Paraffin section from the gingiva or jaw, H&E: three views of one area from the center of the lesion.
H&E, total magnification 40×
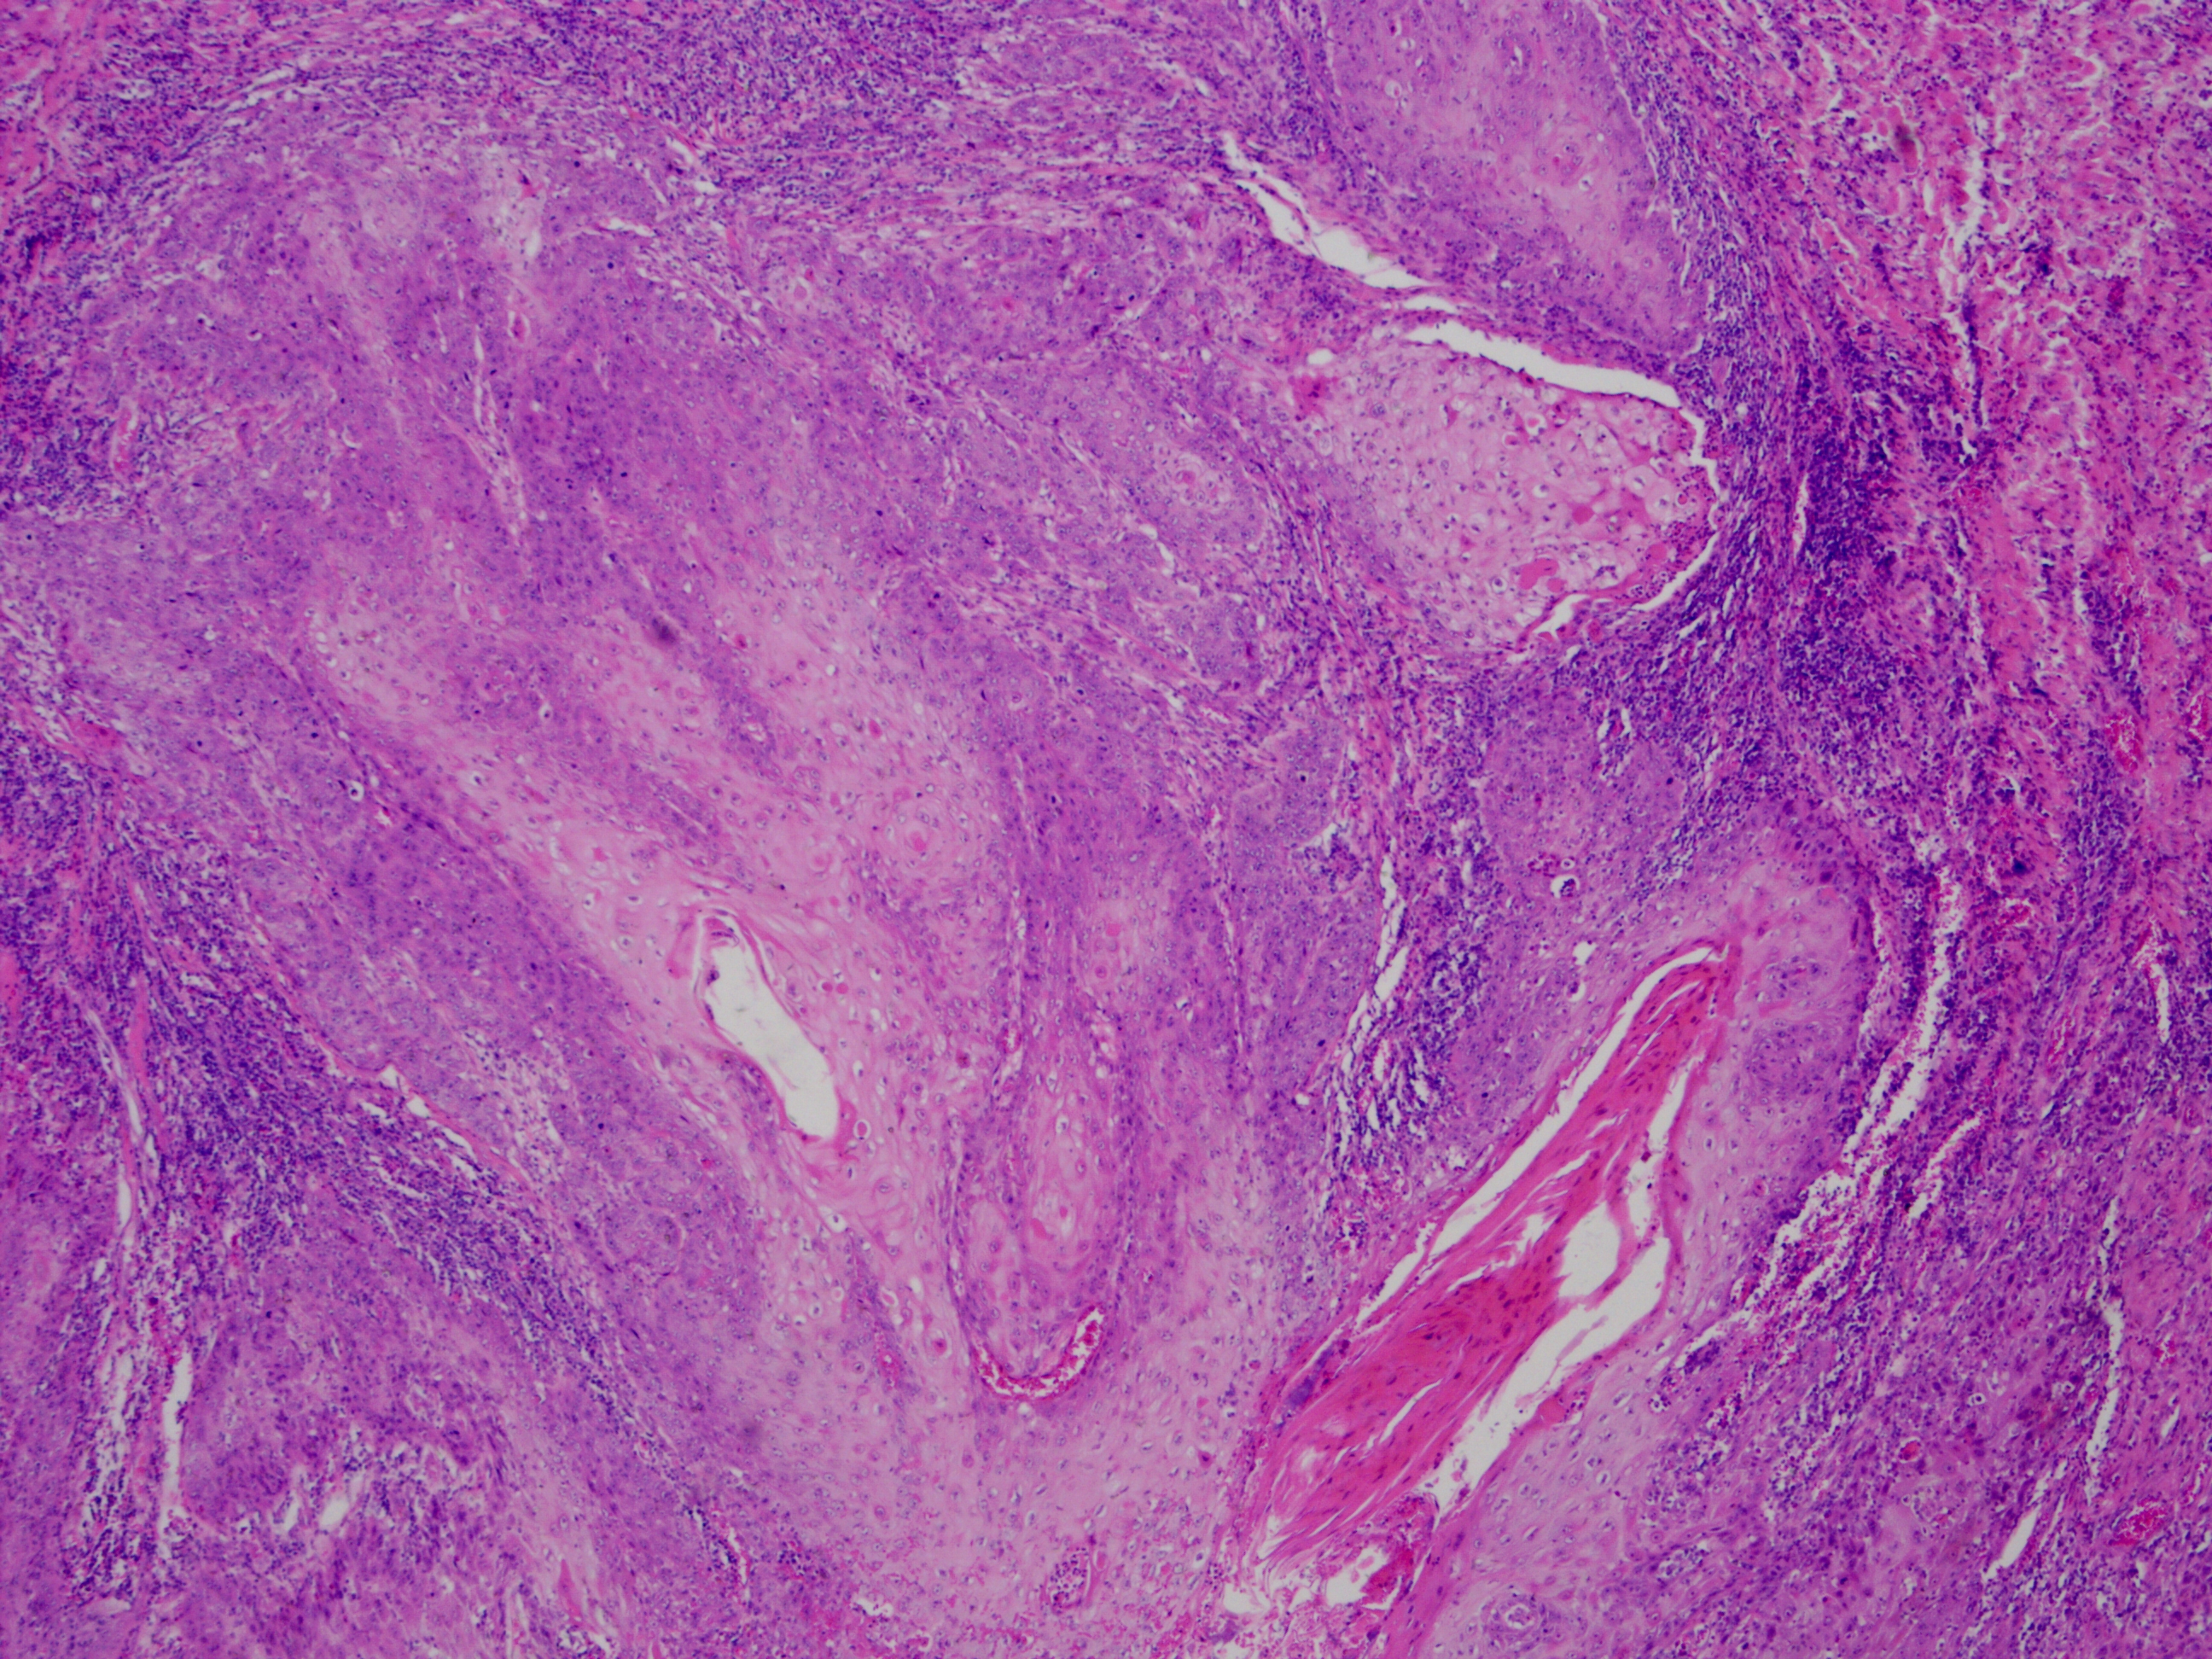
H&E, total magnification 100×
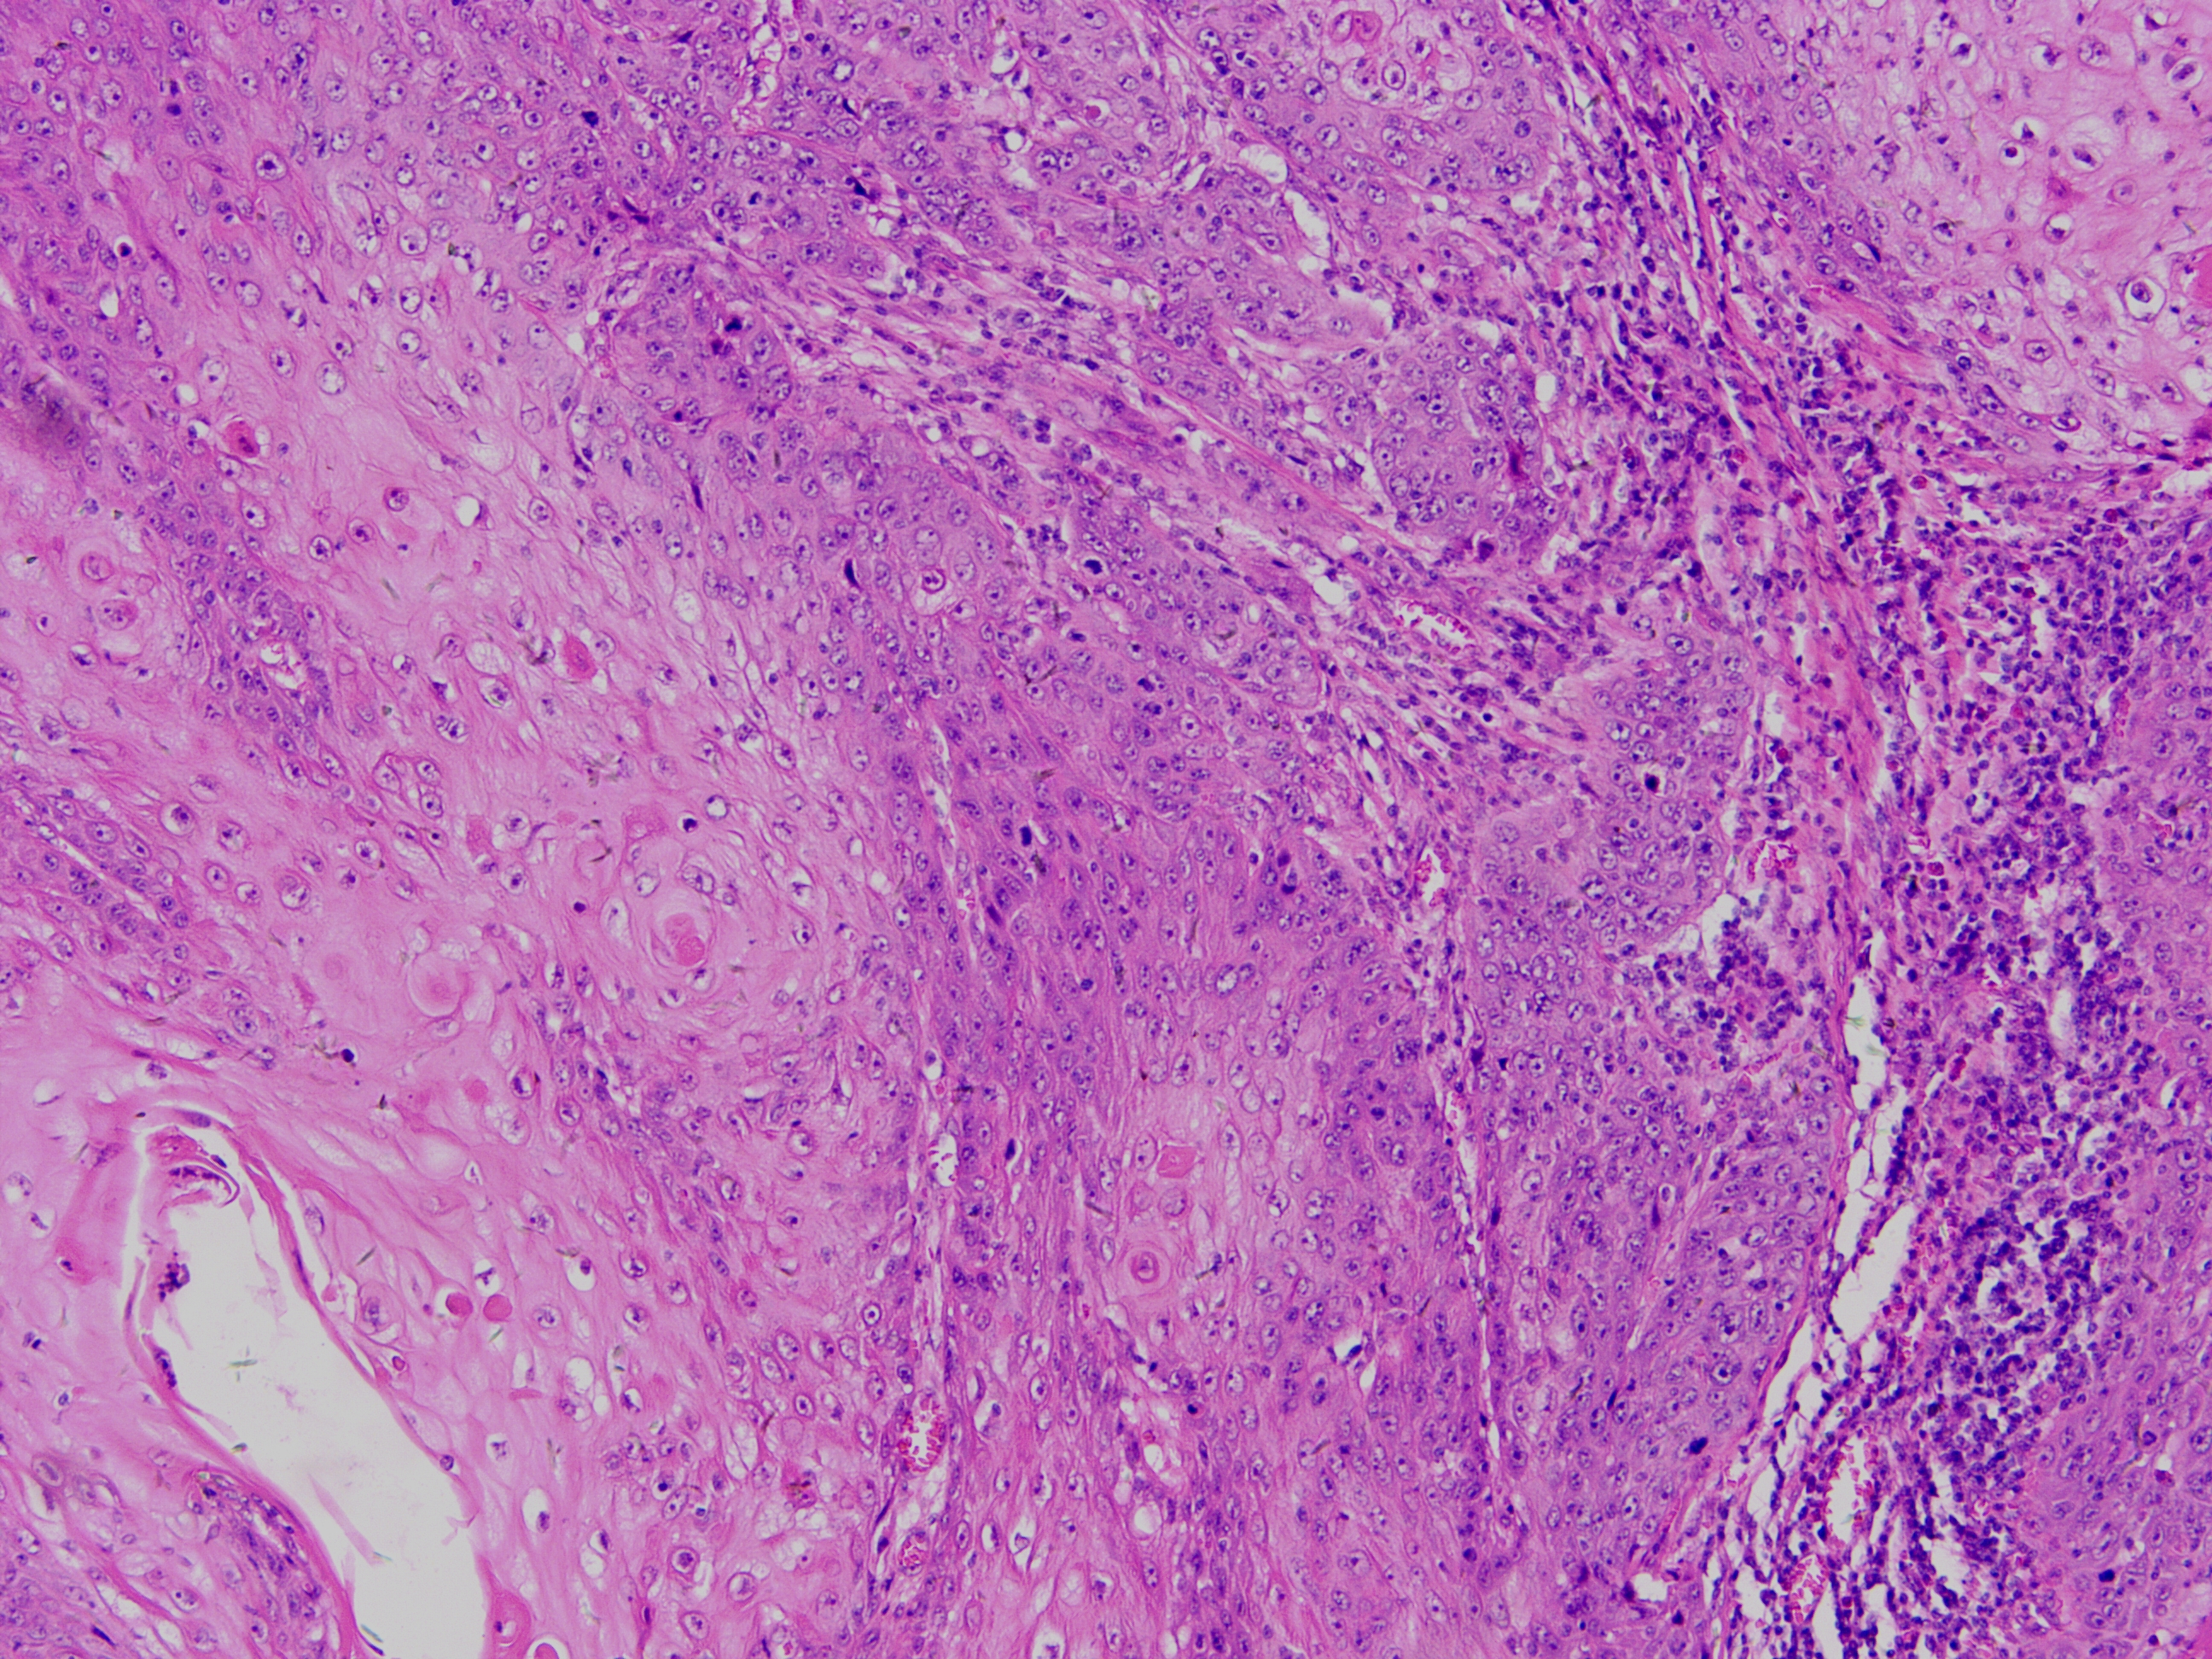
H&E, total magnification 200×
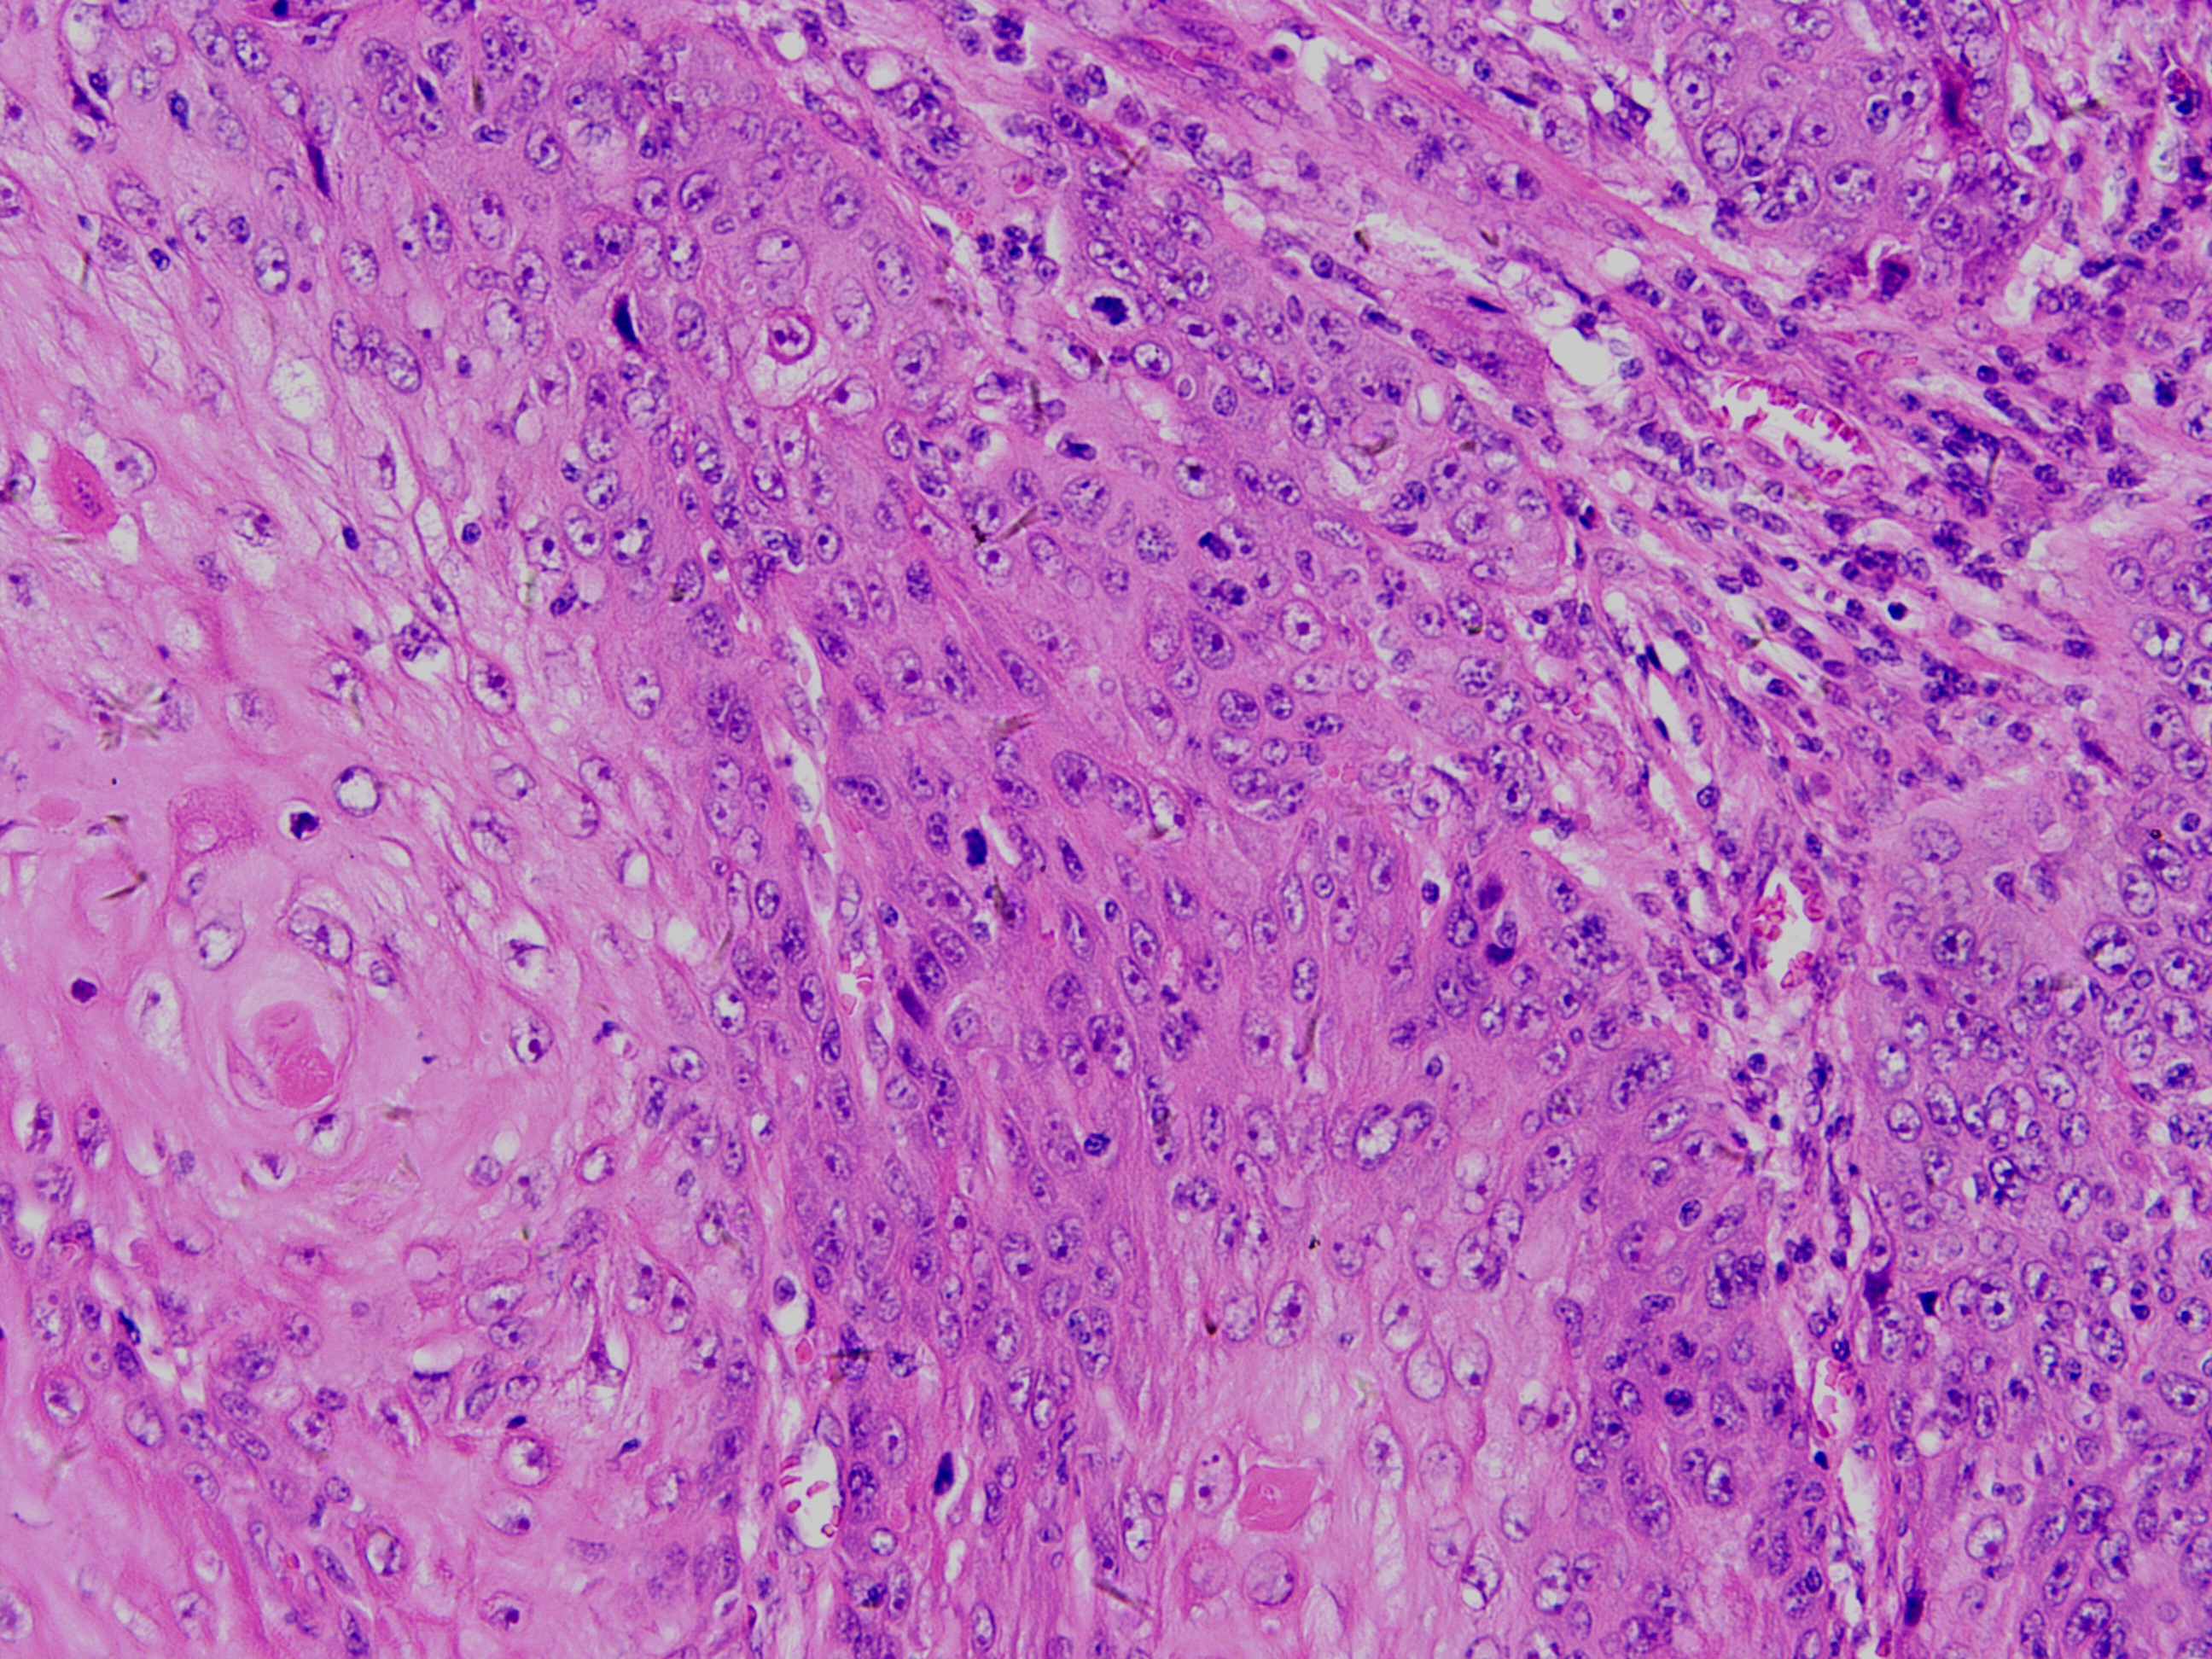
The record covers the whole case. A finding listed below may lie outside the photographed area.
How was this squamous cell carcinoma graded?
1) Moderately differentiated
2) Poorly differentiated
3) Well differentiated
Answer: 1) Moderately differentiated.
There is no record of vascular invasion, perineural invasion (PNI) or lymph node metastasis. The resection margin was negative.